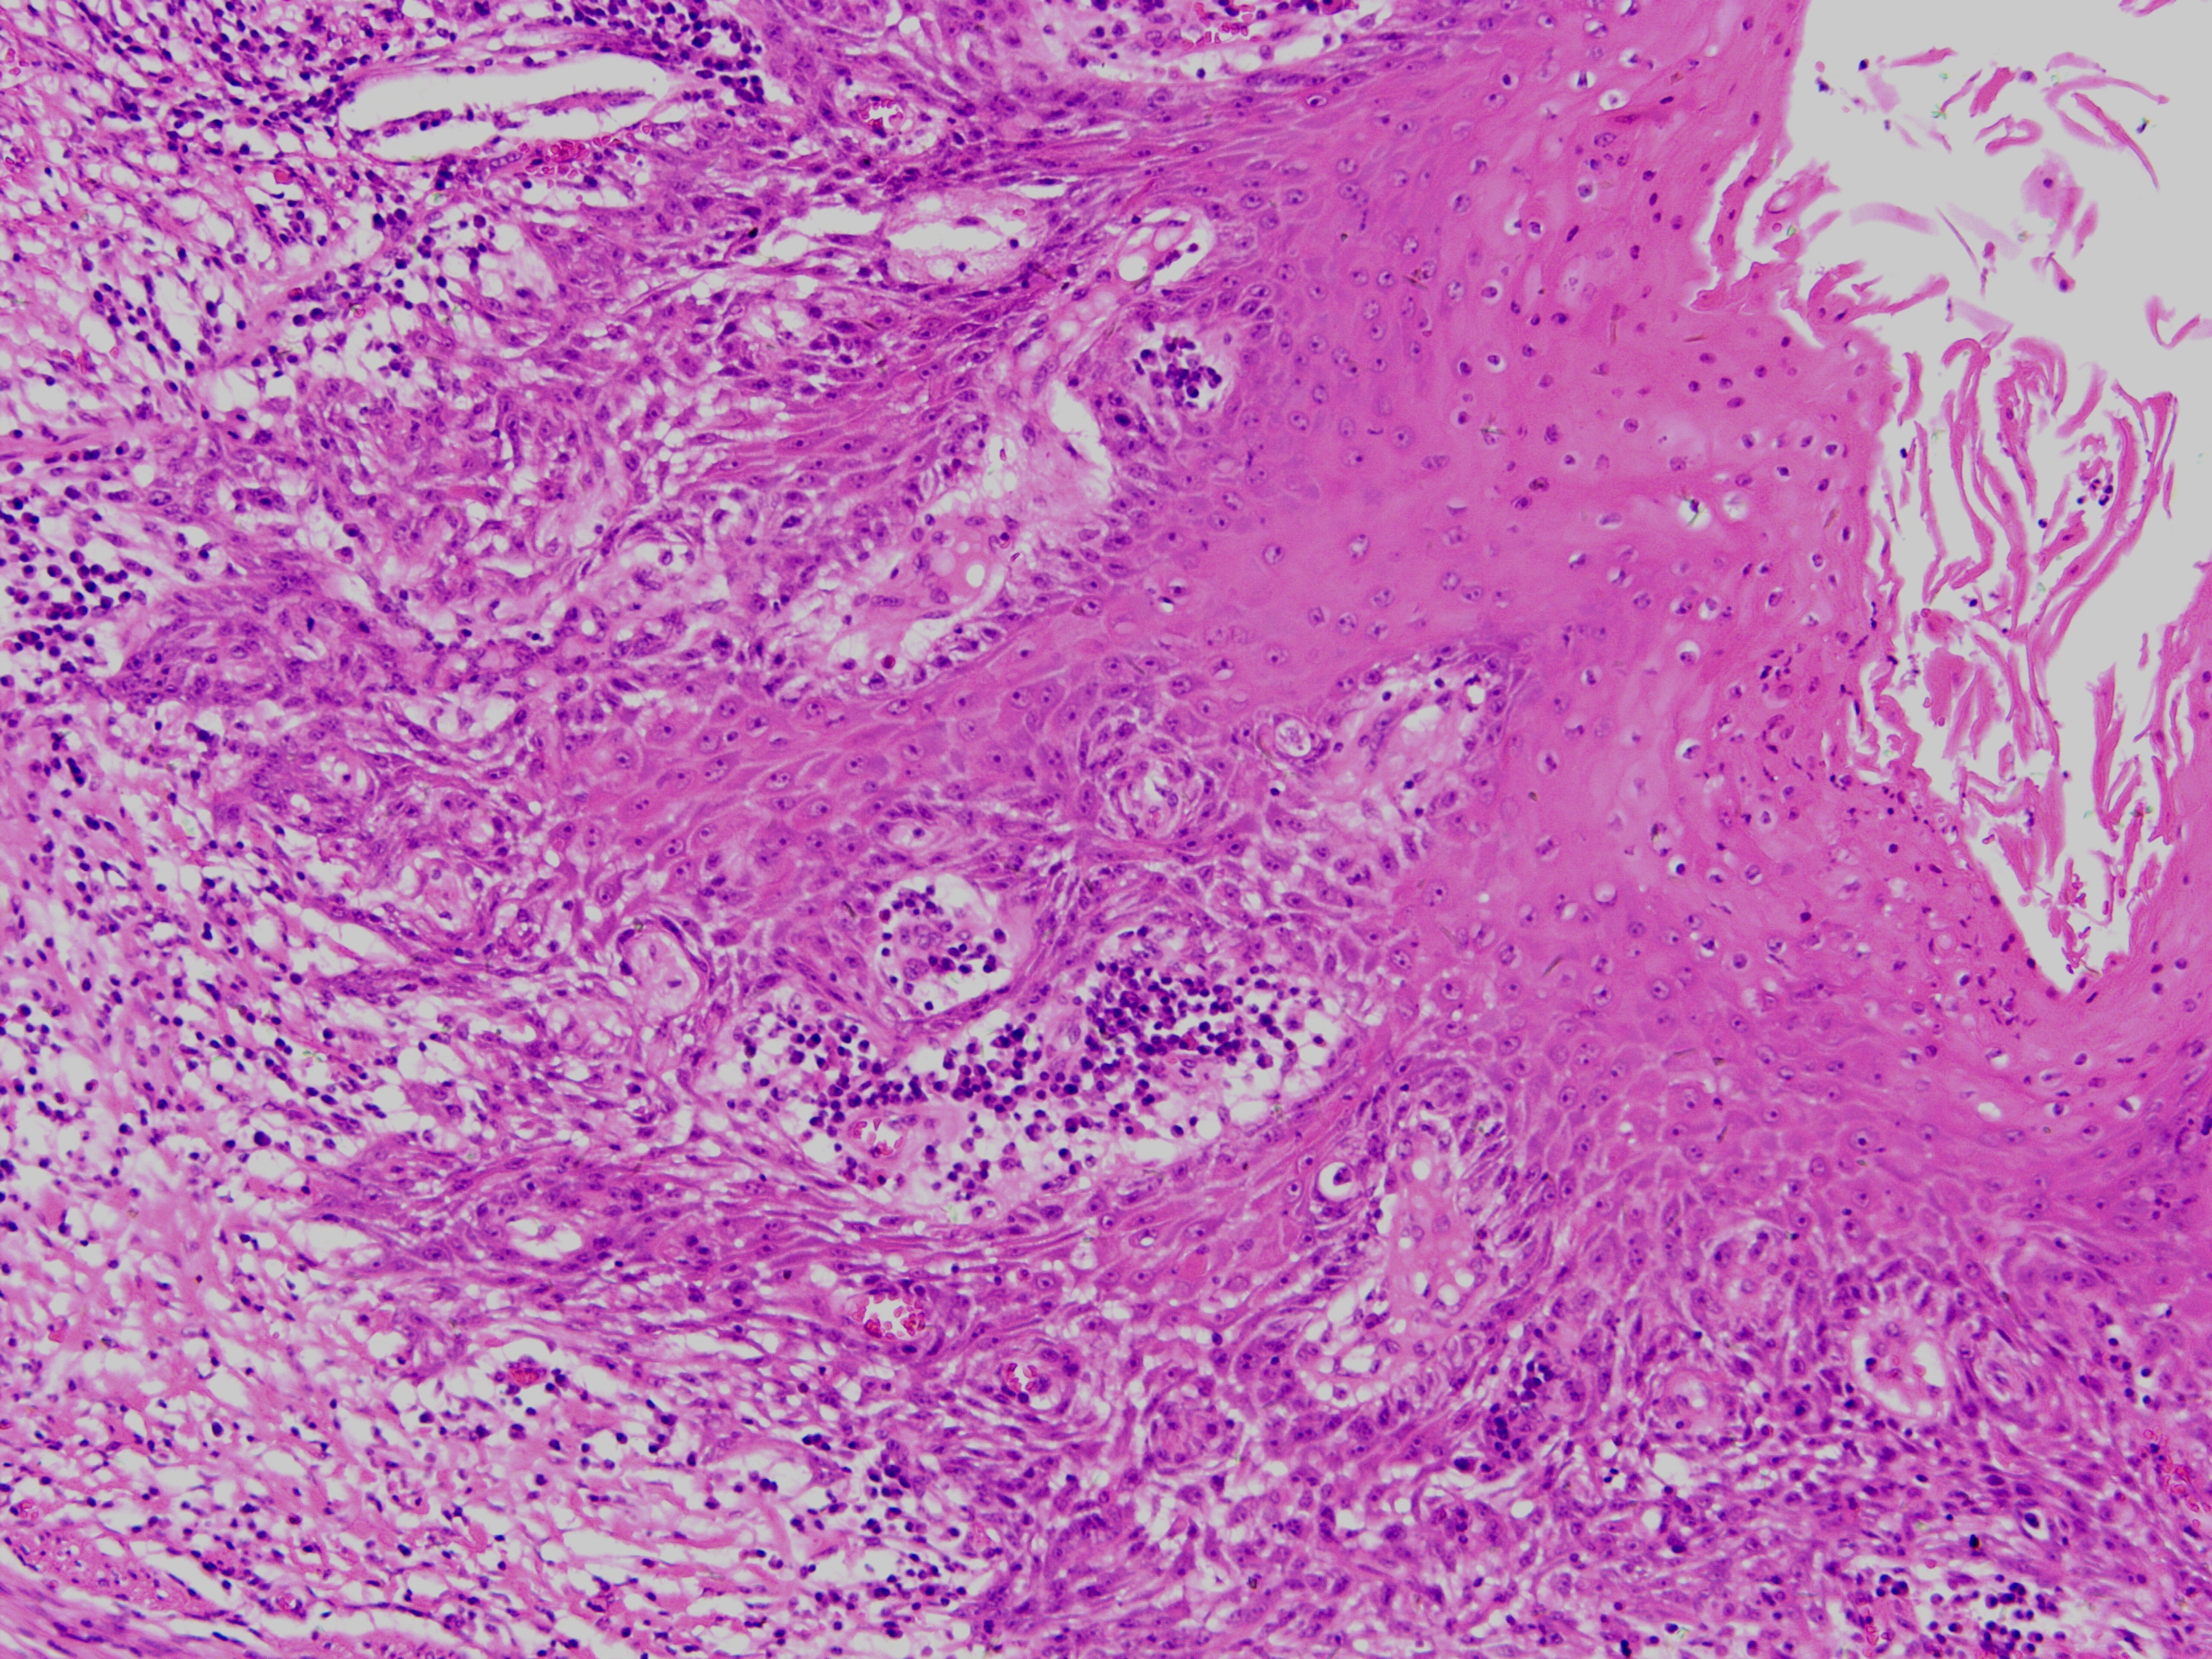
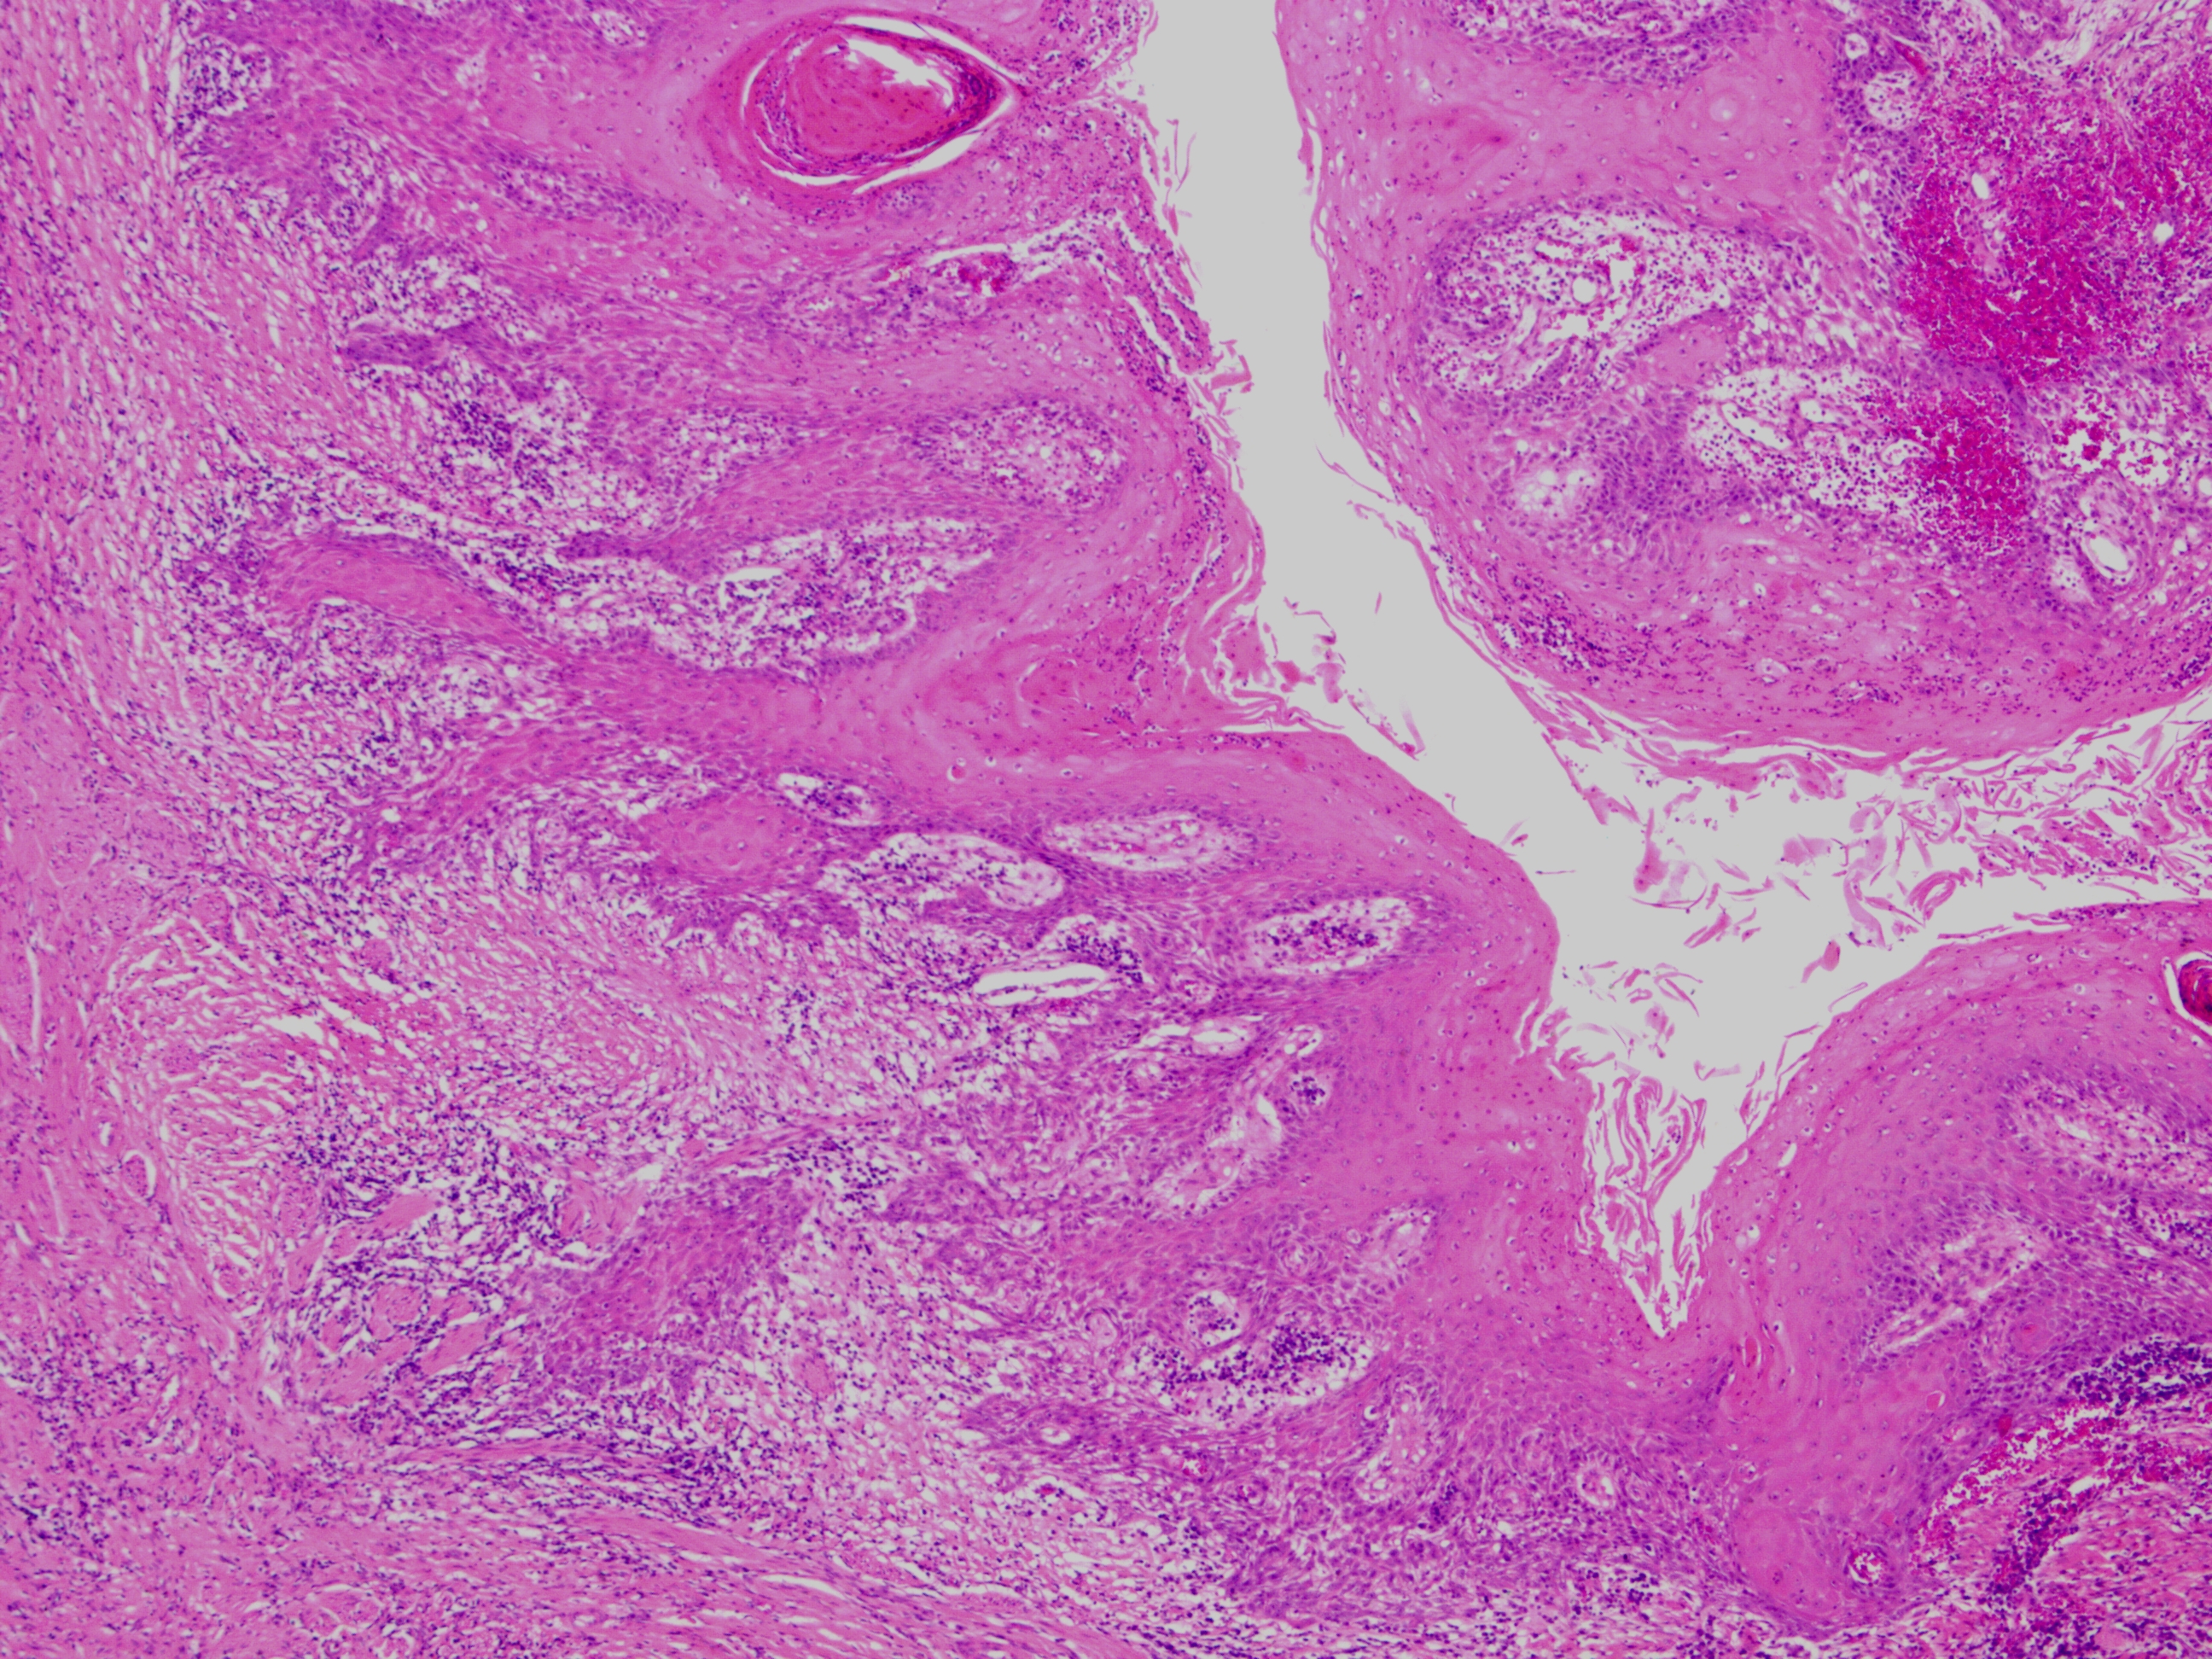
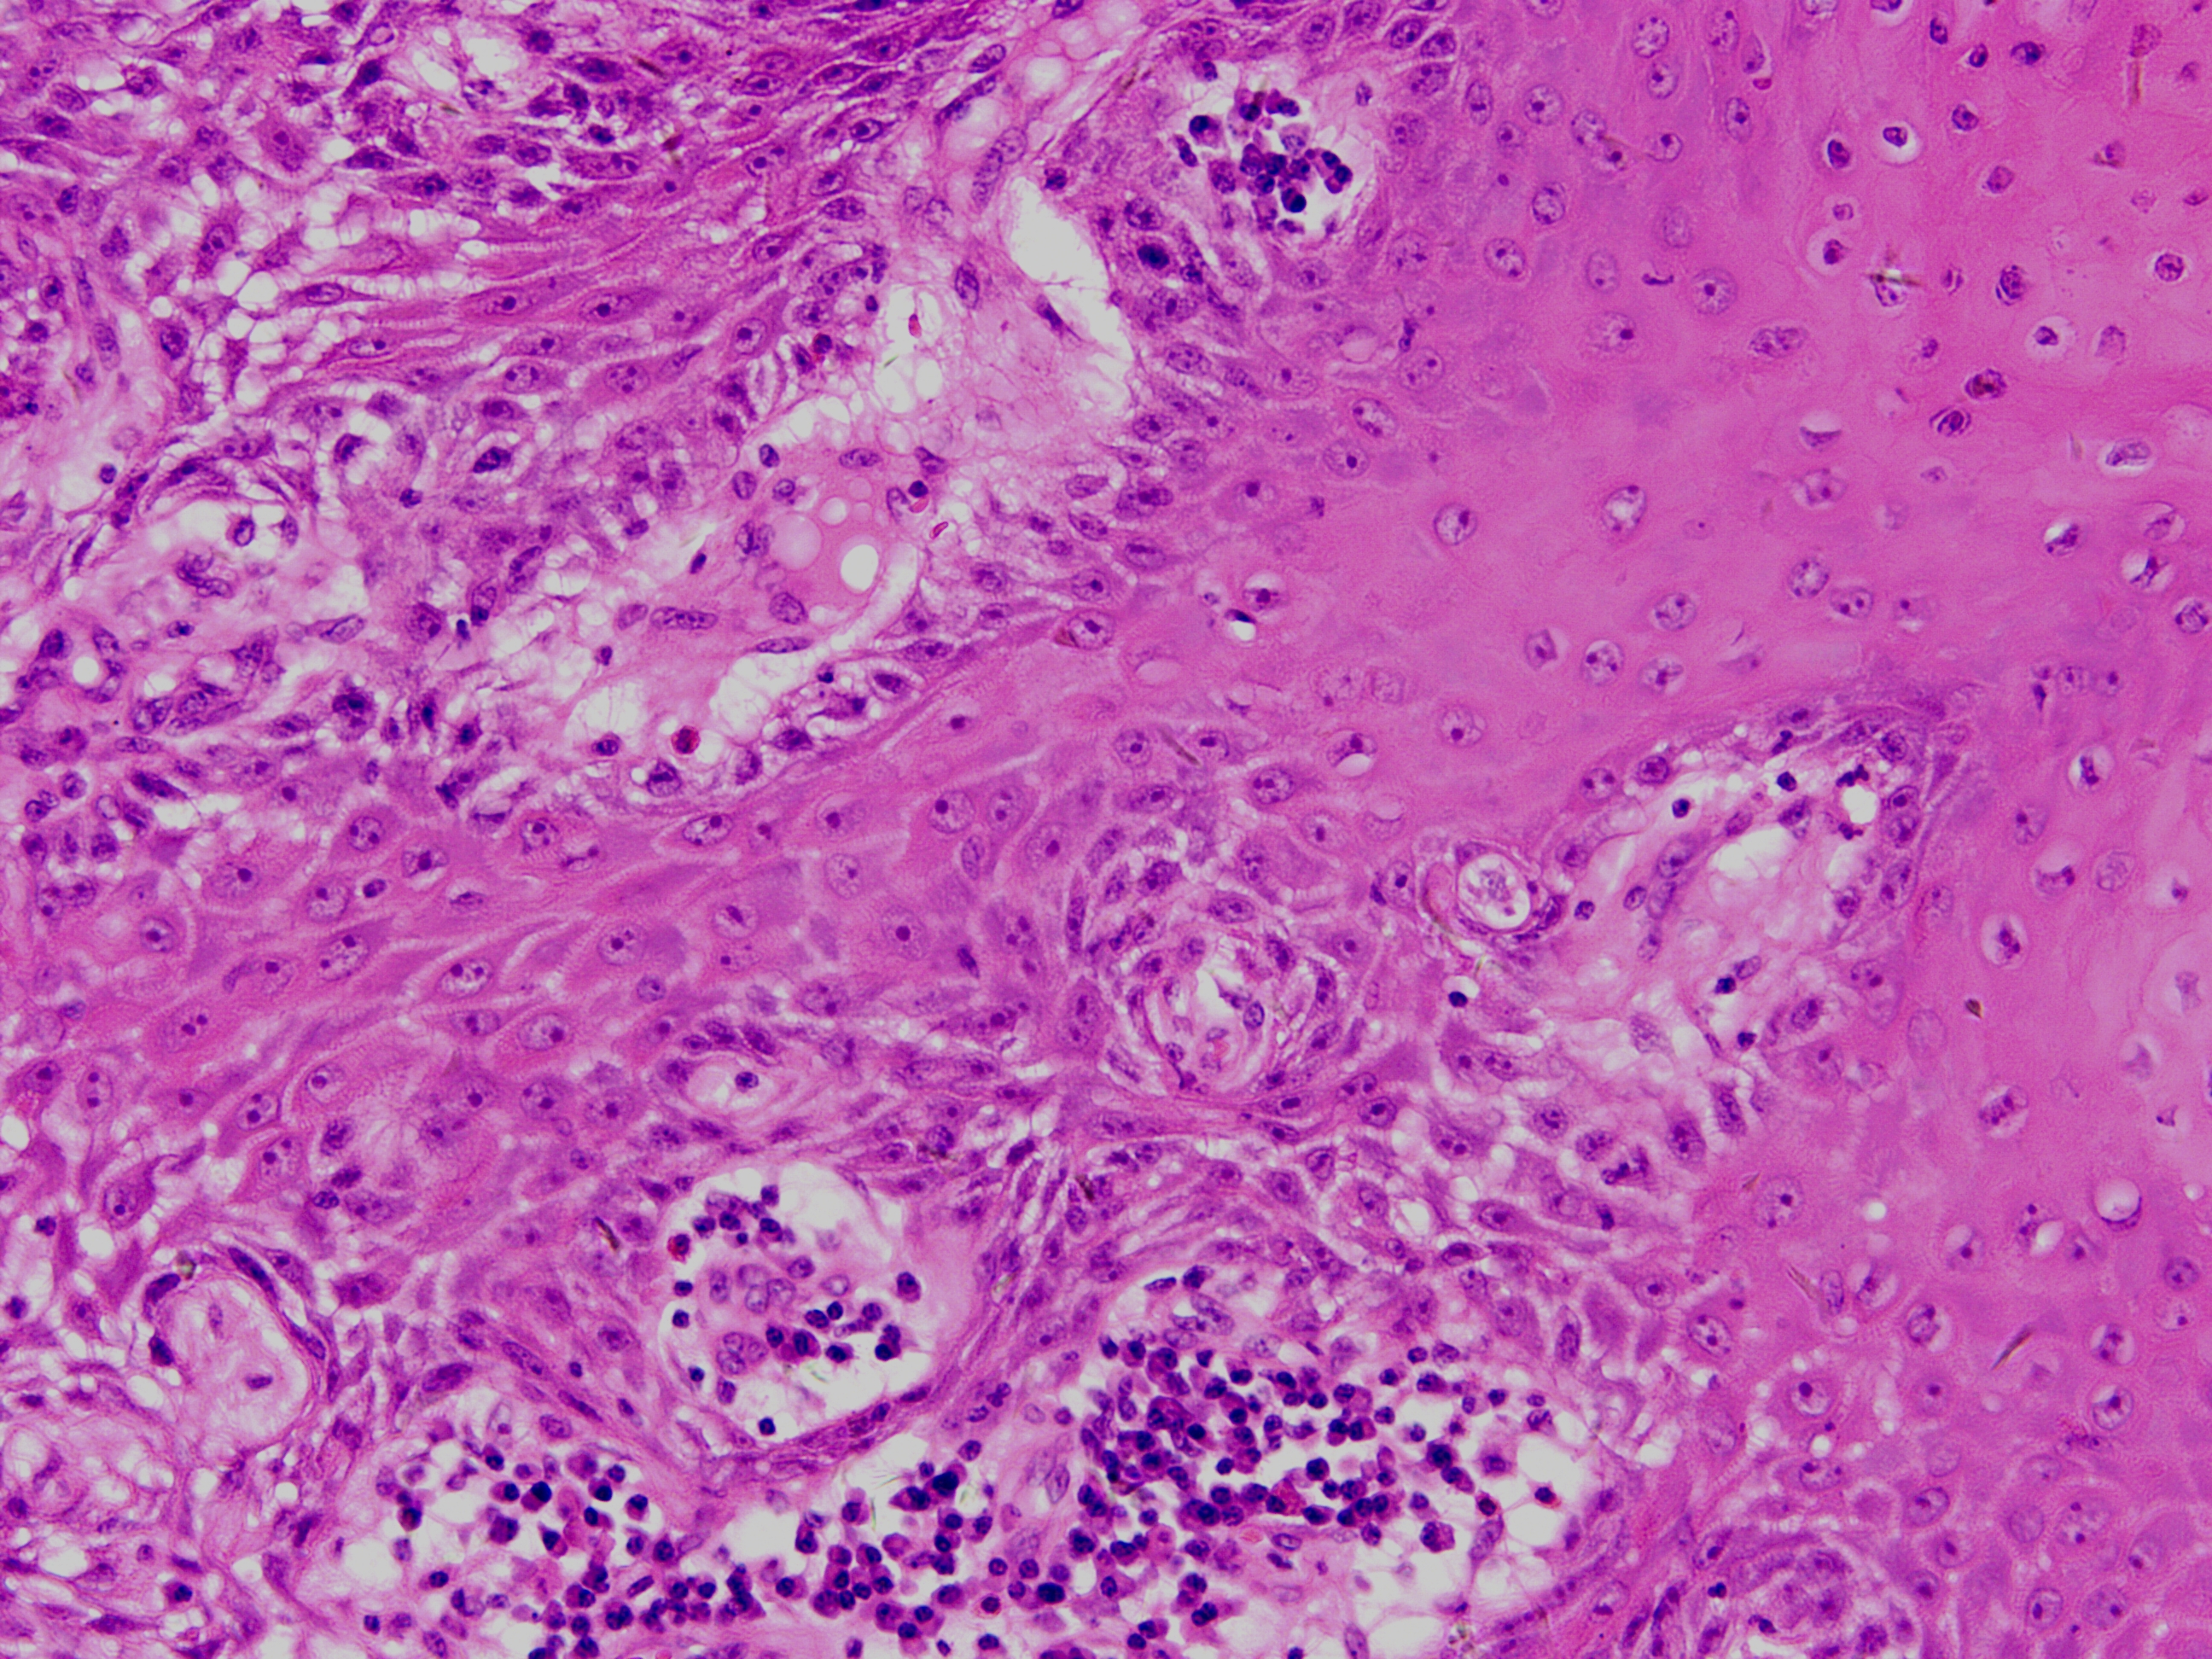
H&E-stained tissue from a patient who had surgery for a lesion of the gingiva or jaw. The photos show the lesion at ×100, ×40 and ×200, in that order.
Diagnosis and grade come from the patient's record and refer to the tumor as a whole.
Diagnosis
Well differentiated oral squamous cell carcinoma.